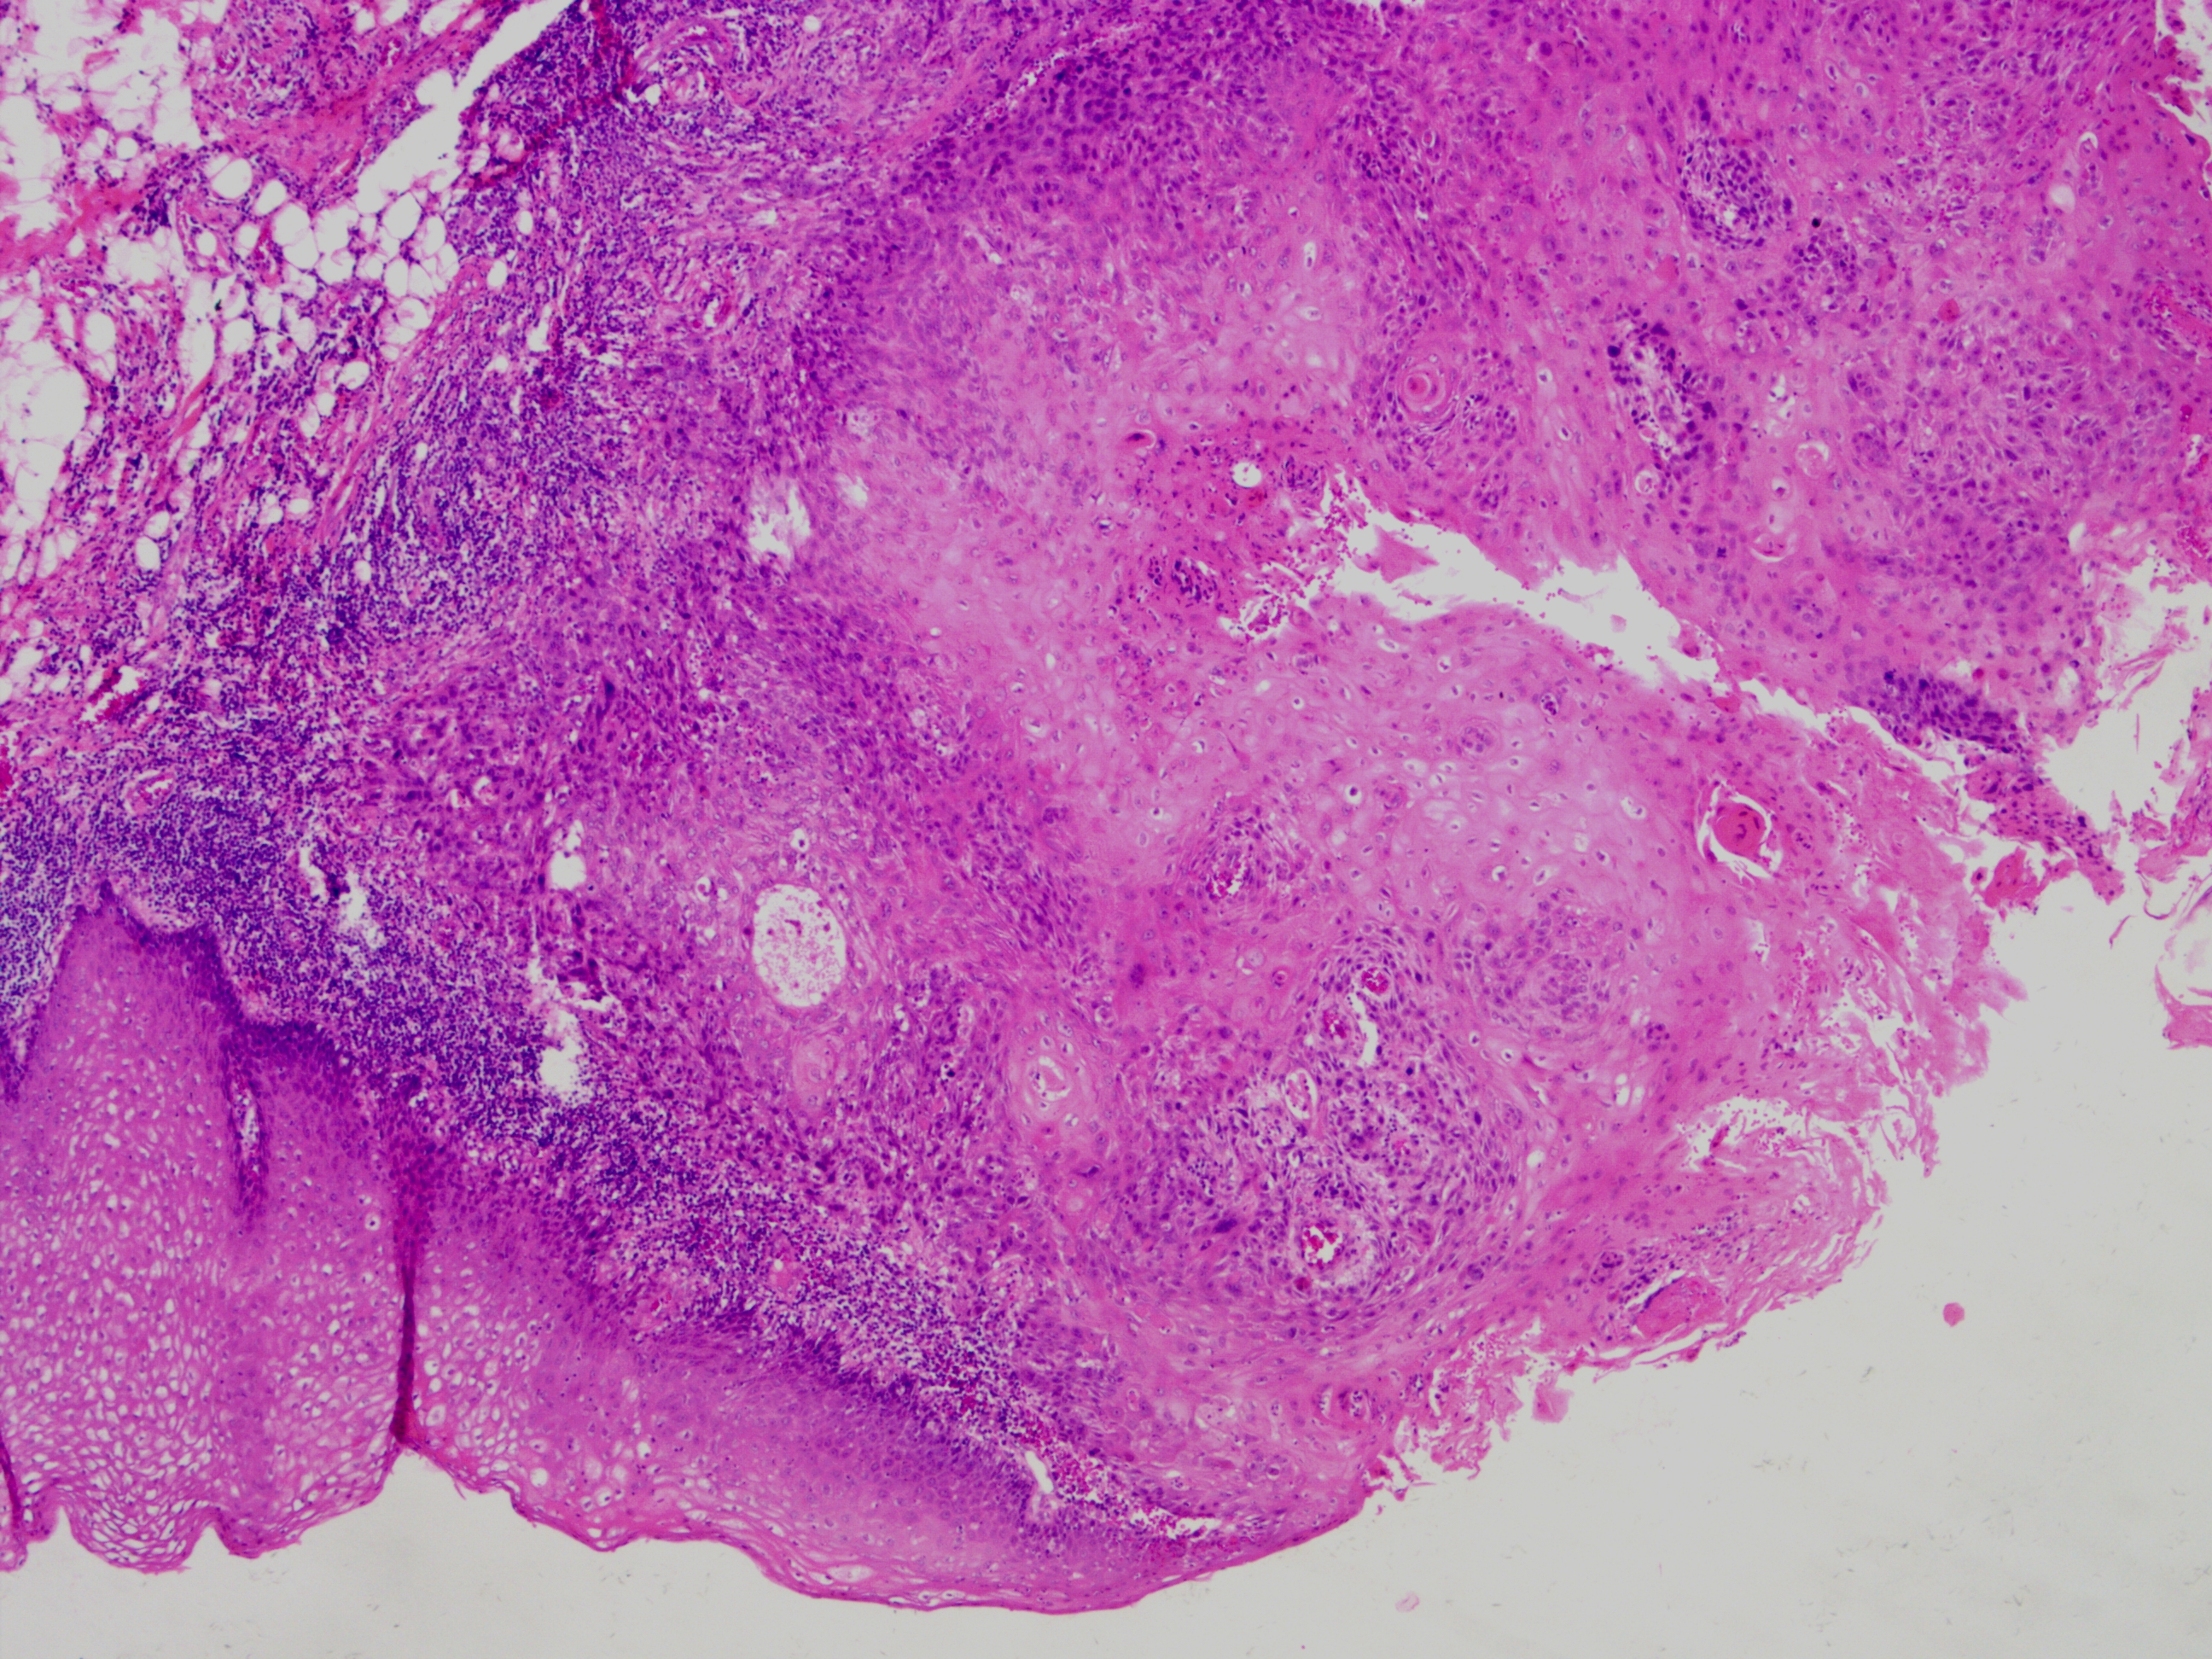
View 1: 4× objective.
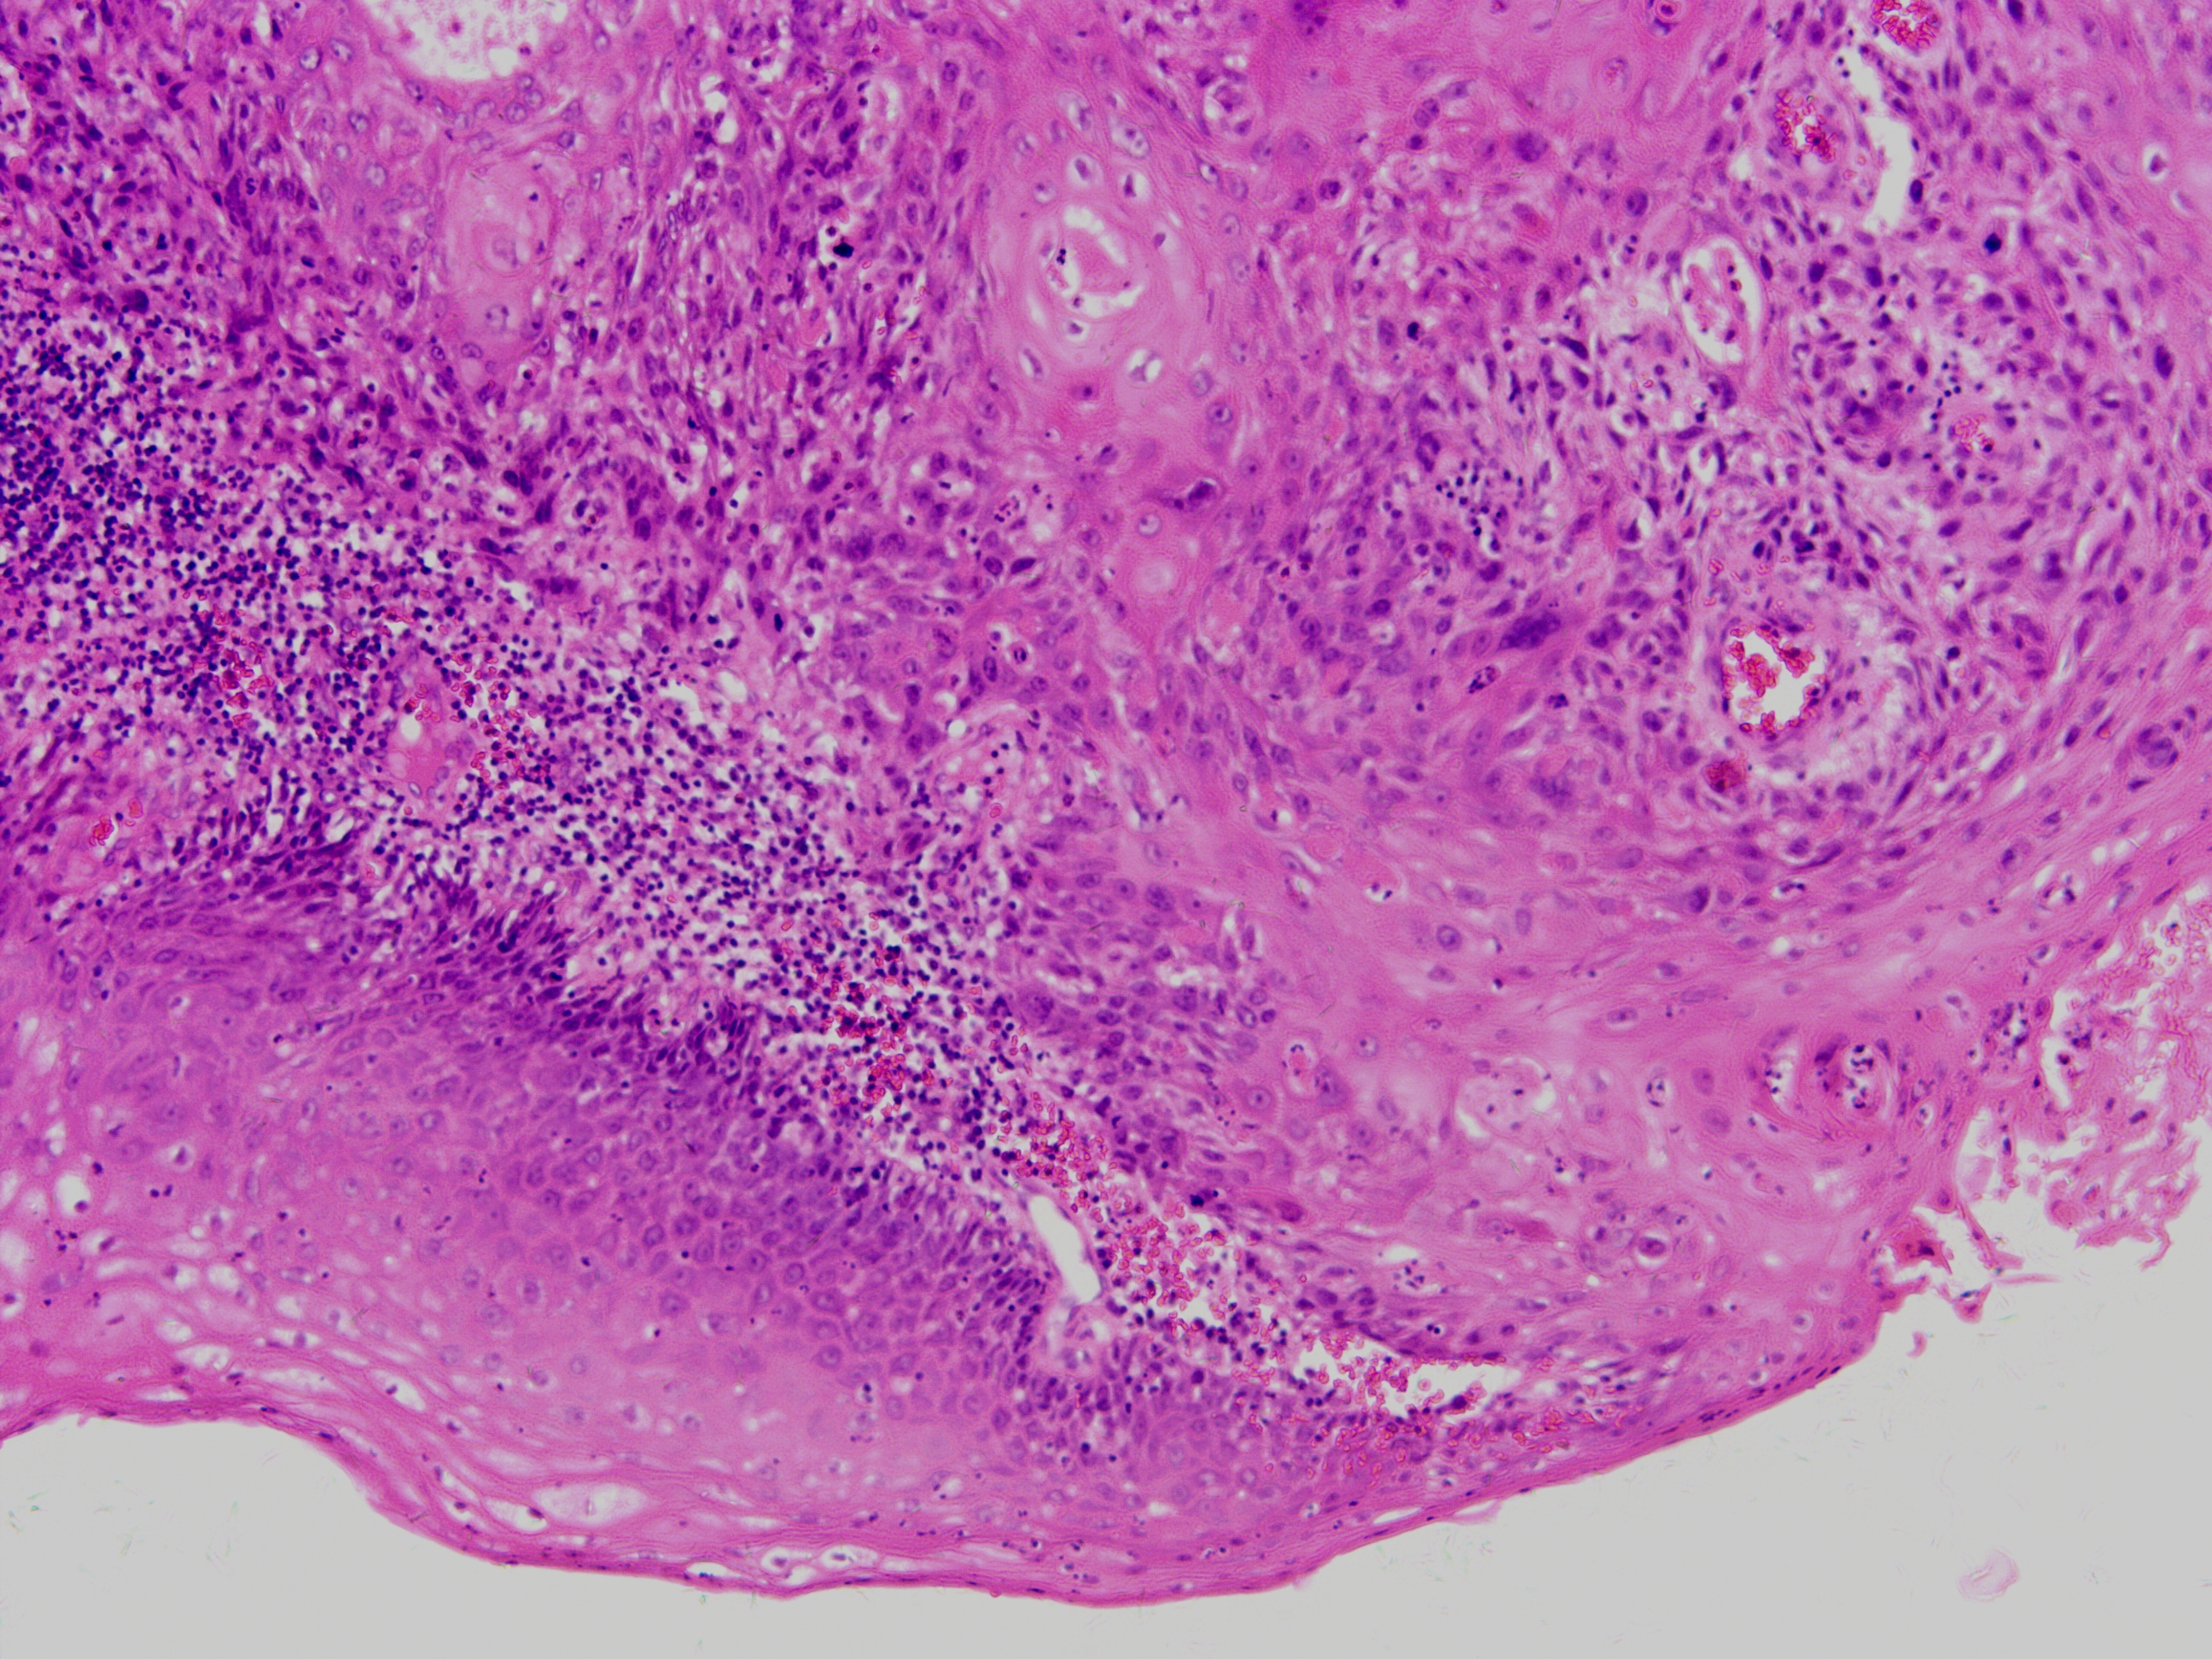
View 2: 10× objective.
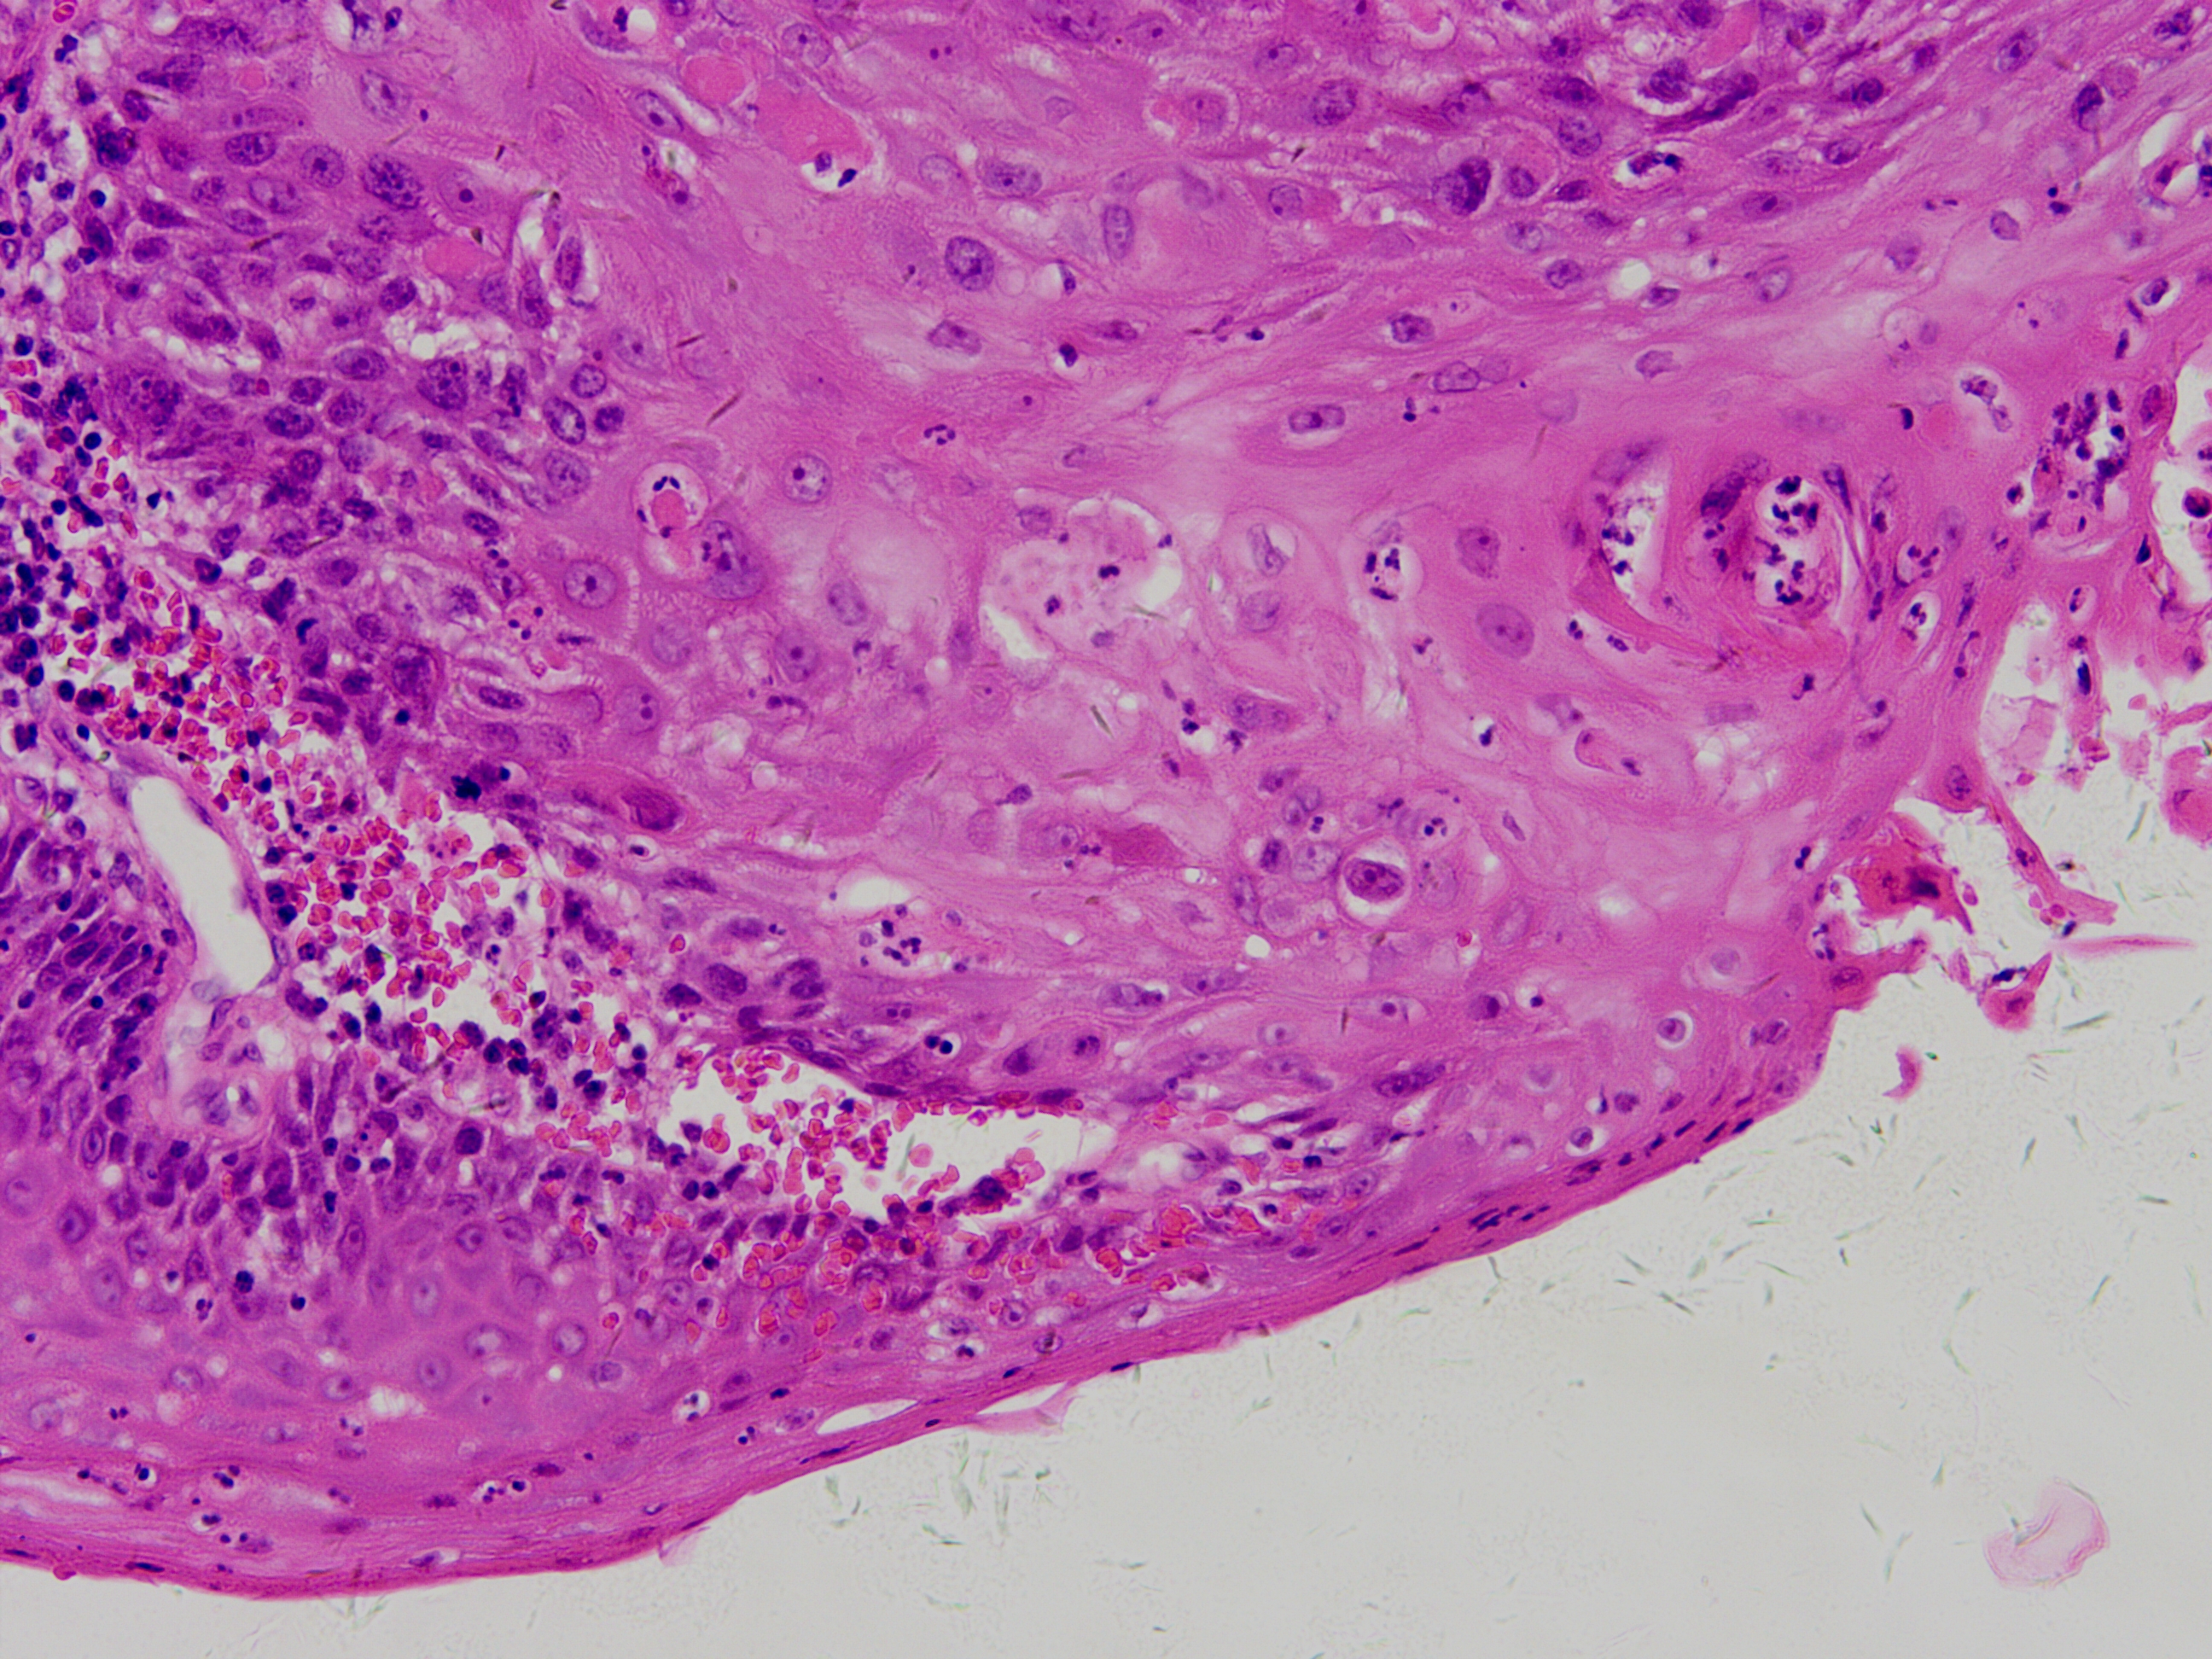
View 3: 20× objective.
Light microscopy, hematoxylin and eosin stain, tissue from the tongue. In view is the tumor.
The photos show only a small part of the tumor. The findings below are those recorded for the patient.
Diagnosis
Oral squamous cell carcinoma, well differentiated.
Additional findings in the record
The patient's record lists perineural invasion and regional lymph node metastasis. No evidence of vascular invasion is recorded. The surgical margin was recorded as negative.